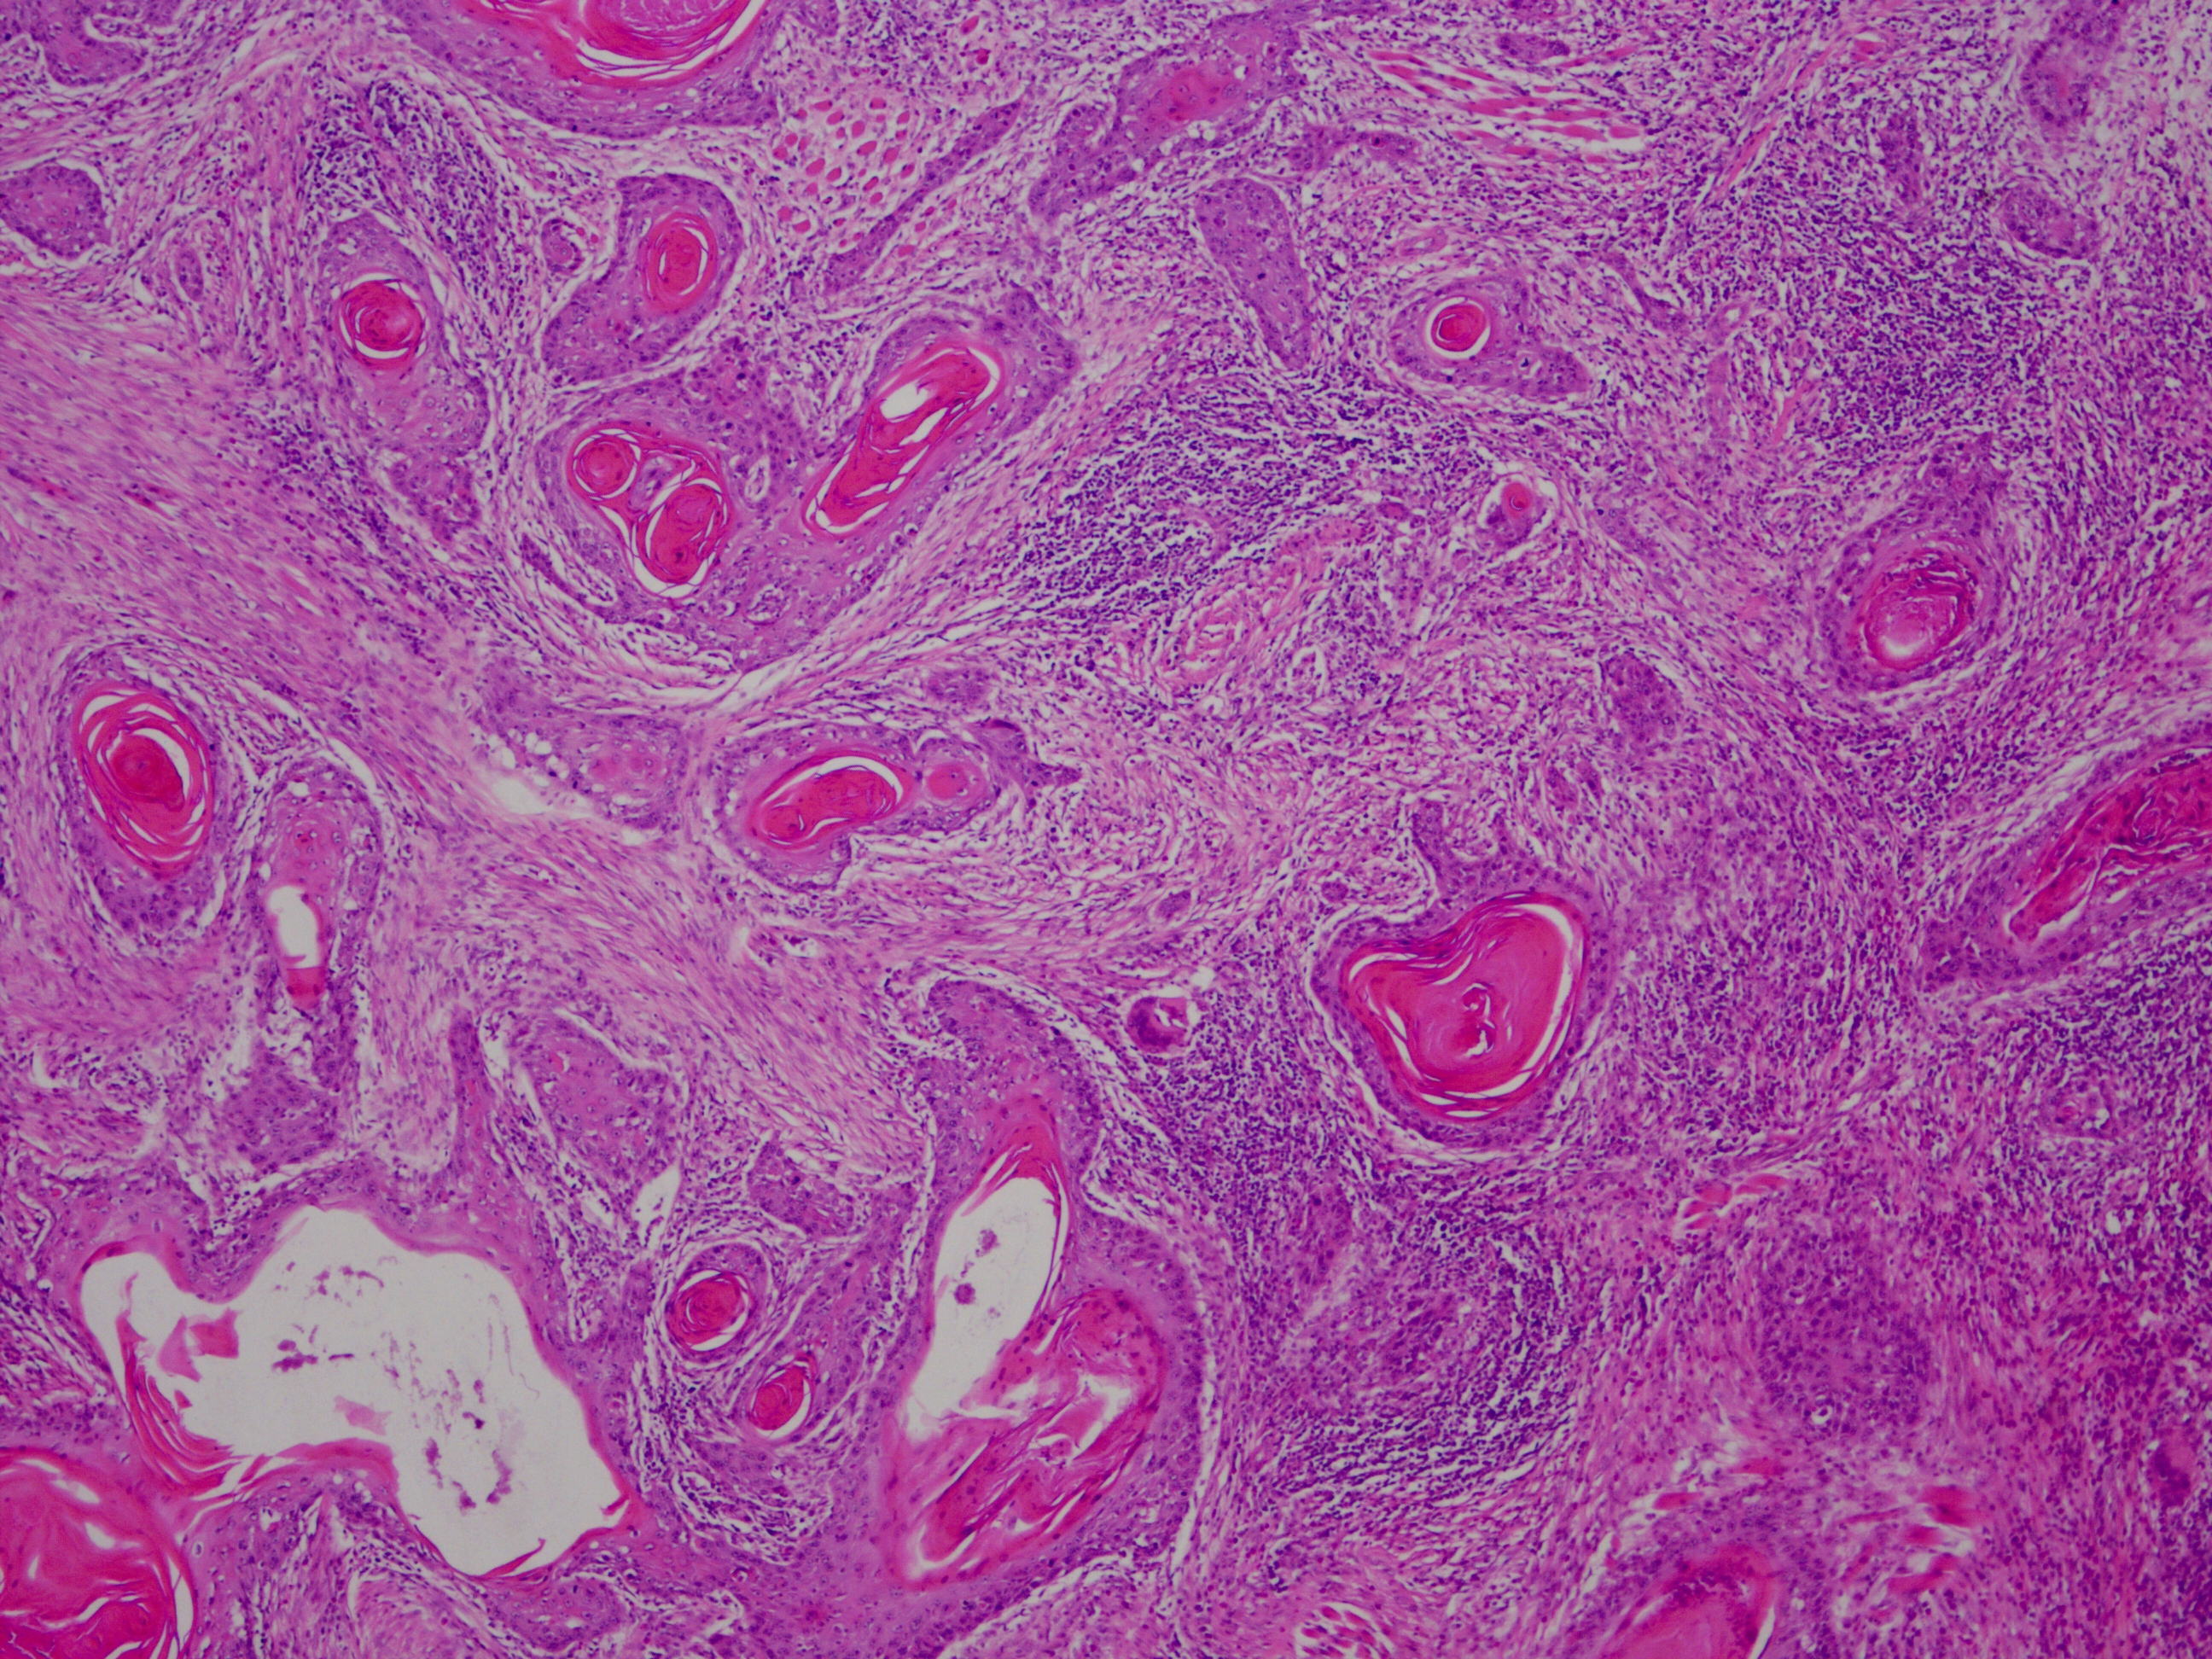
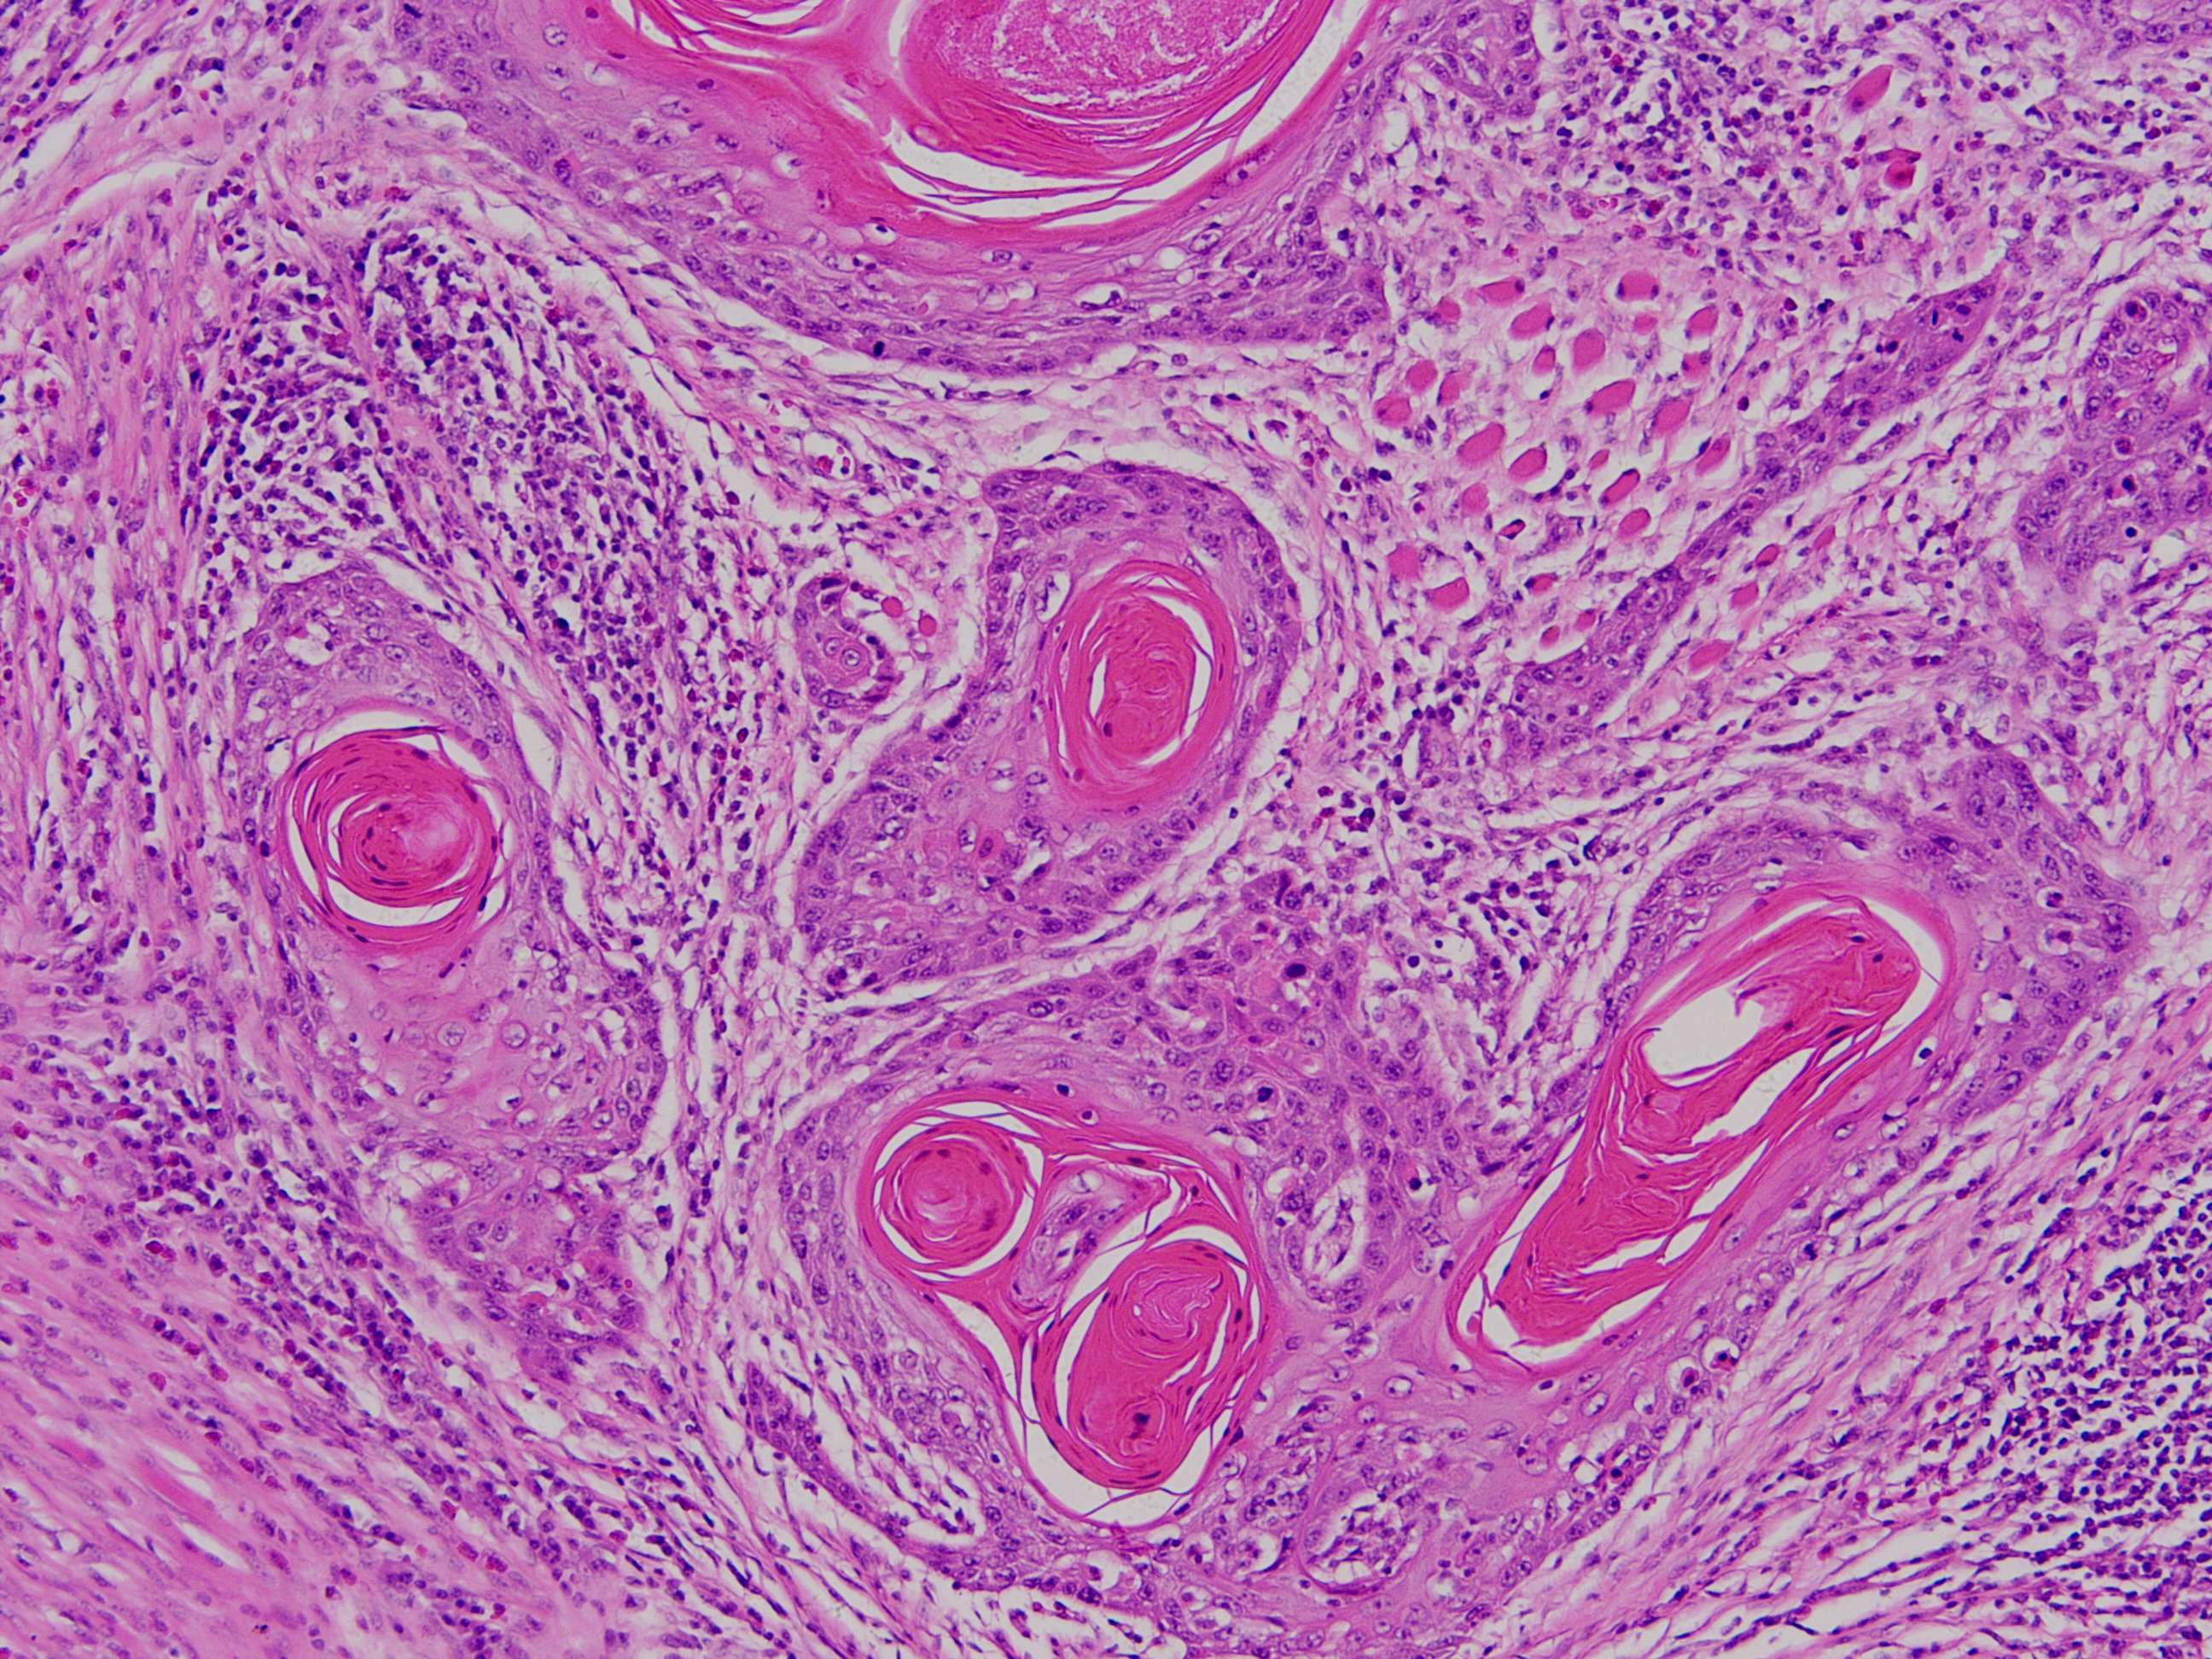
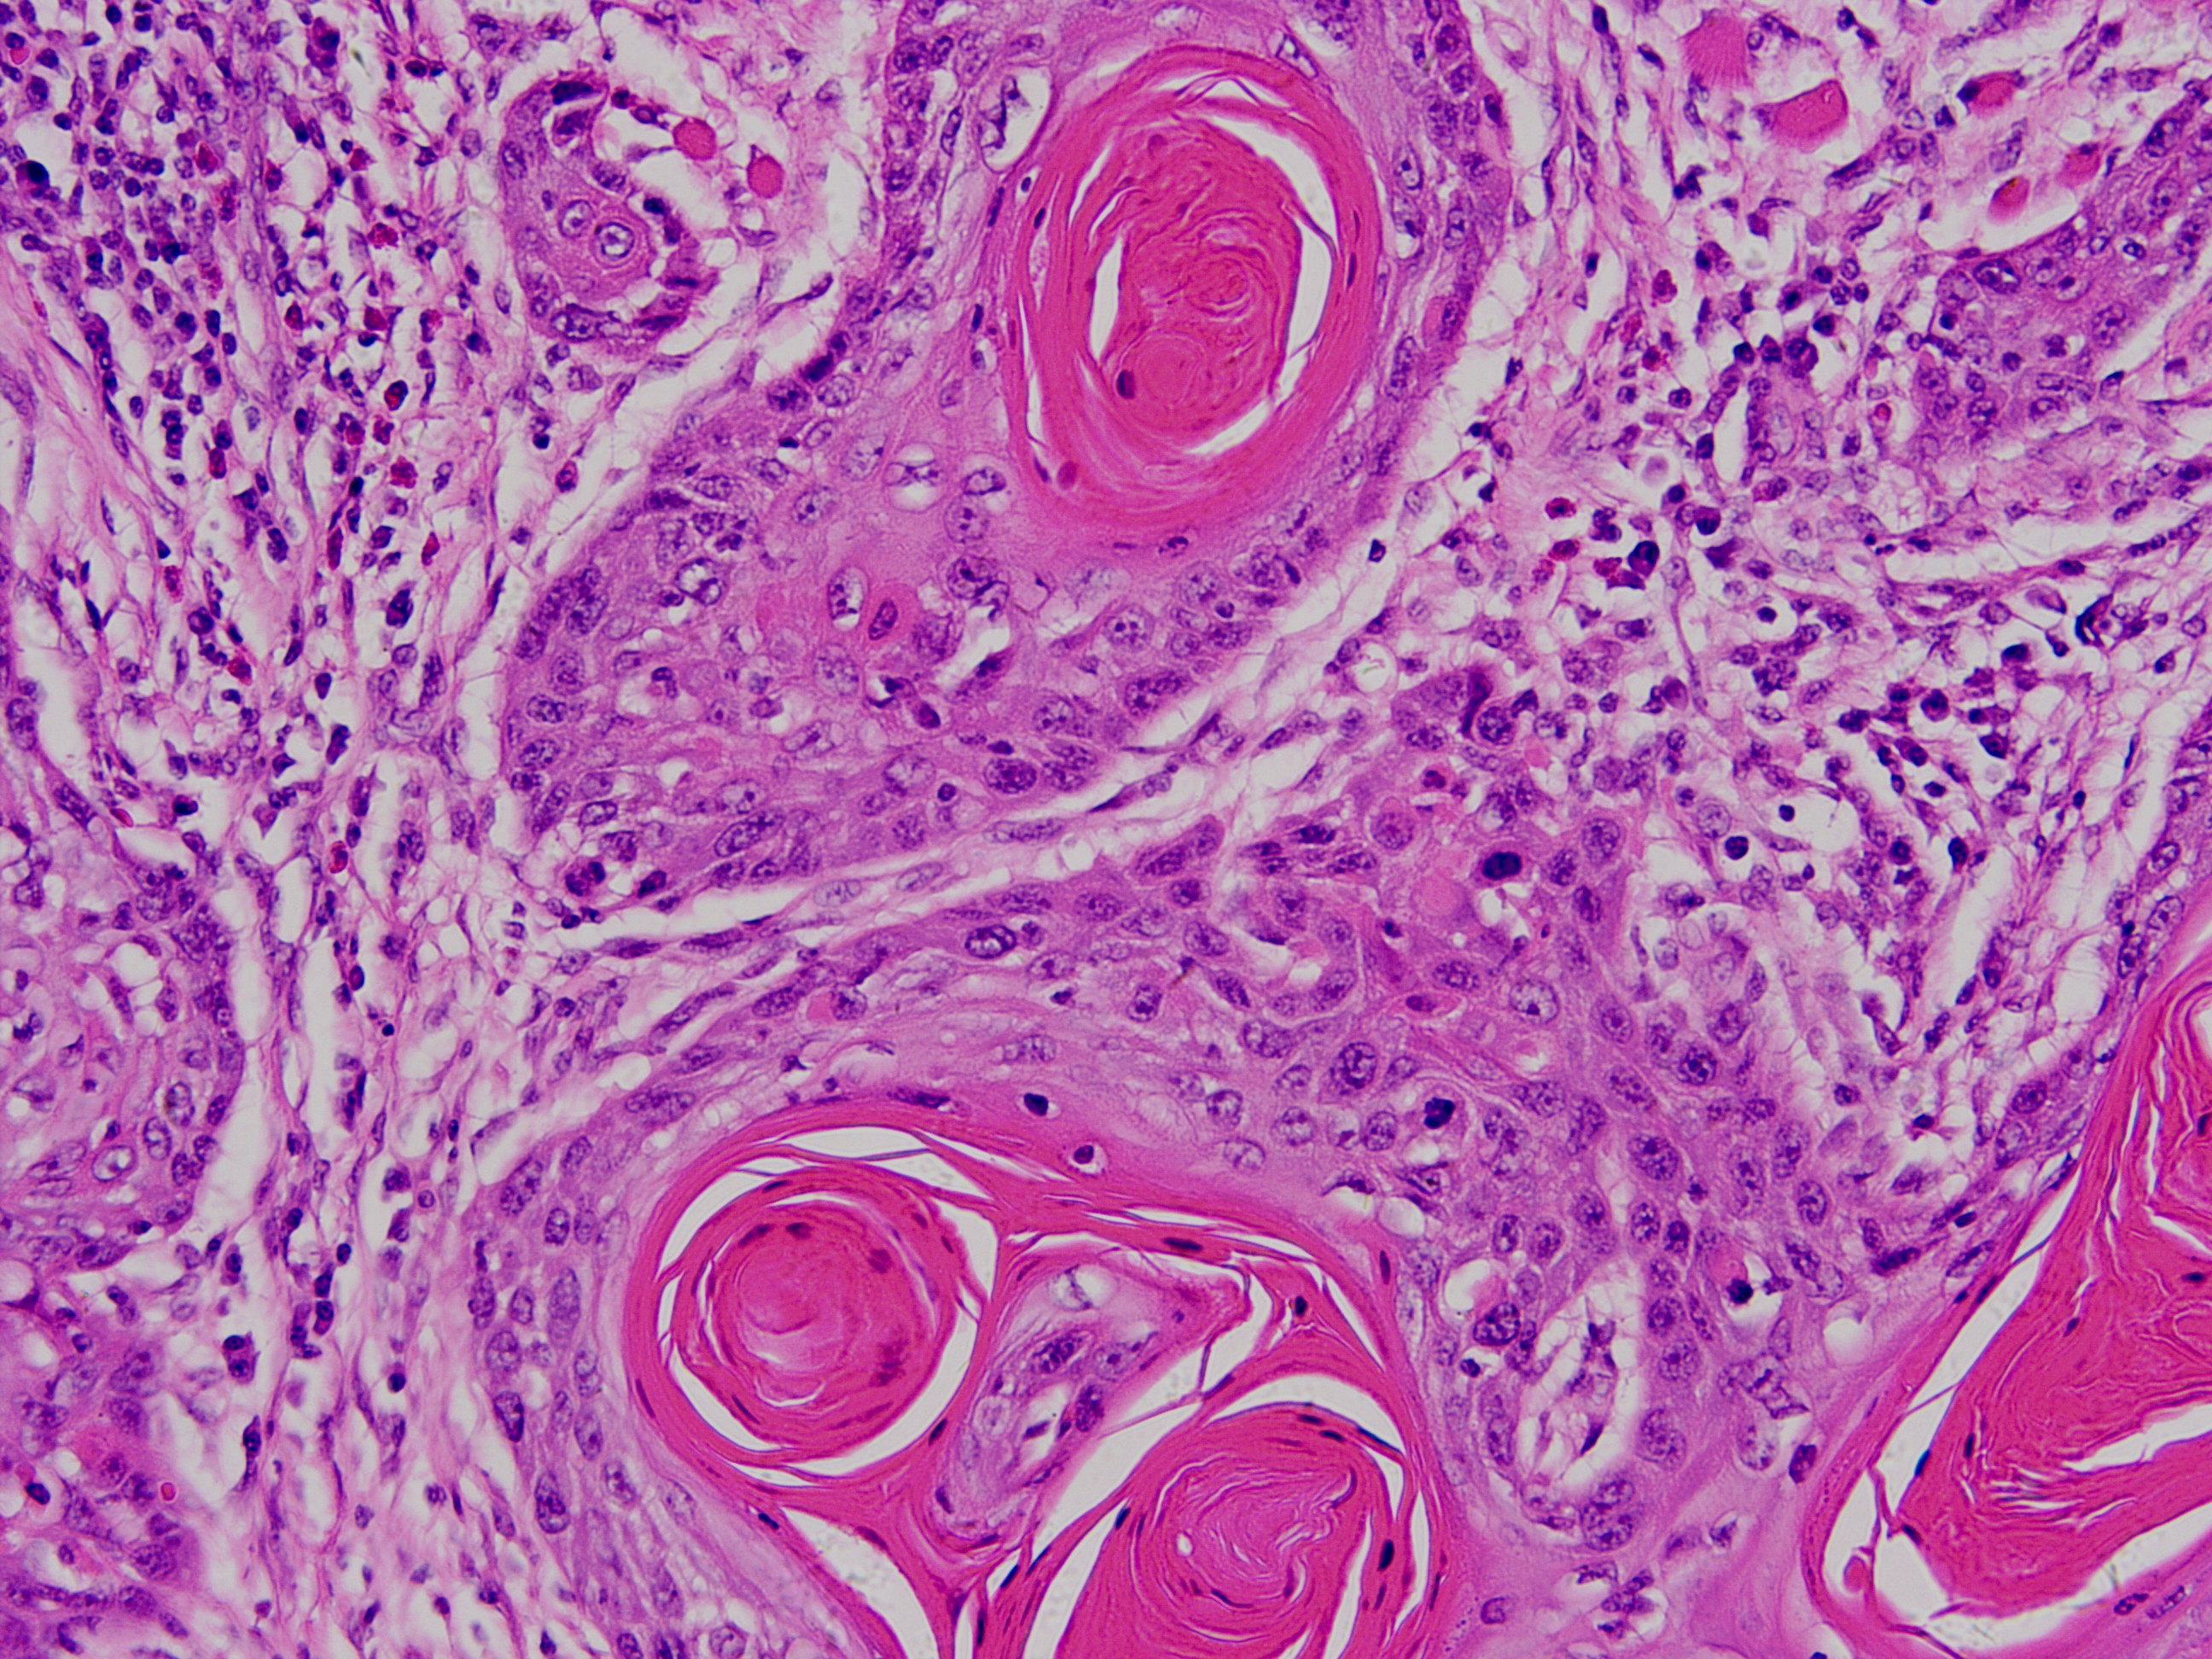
H&E section from the tongue showing the core of the tumor with objectives of 4×, 10× and 20×, in that order.
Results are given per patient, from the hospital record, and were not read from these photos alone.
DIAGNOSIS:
Moderately differentiated squamous cell carcinoma of the tongue.
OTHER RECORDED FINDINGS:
Recorded findings include regional lymph node metastasis. There is no record of vascular invasion or perineural invasion. The surgical margin was clear of tumor.